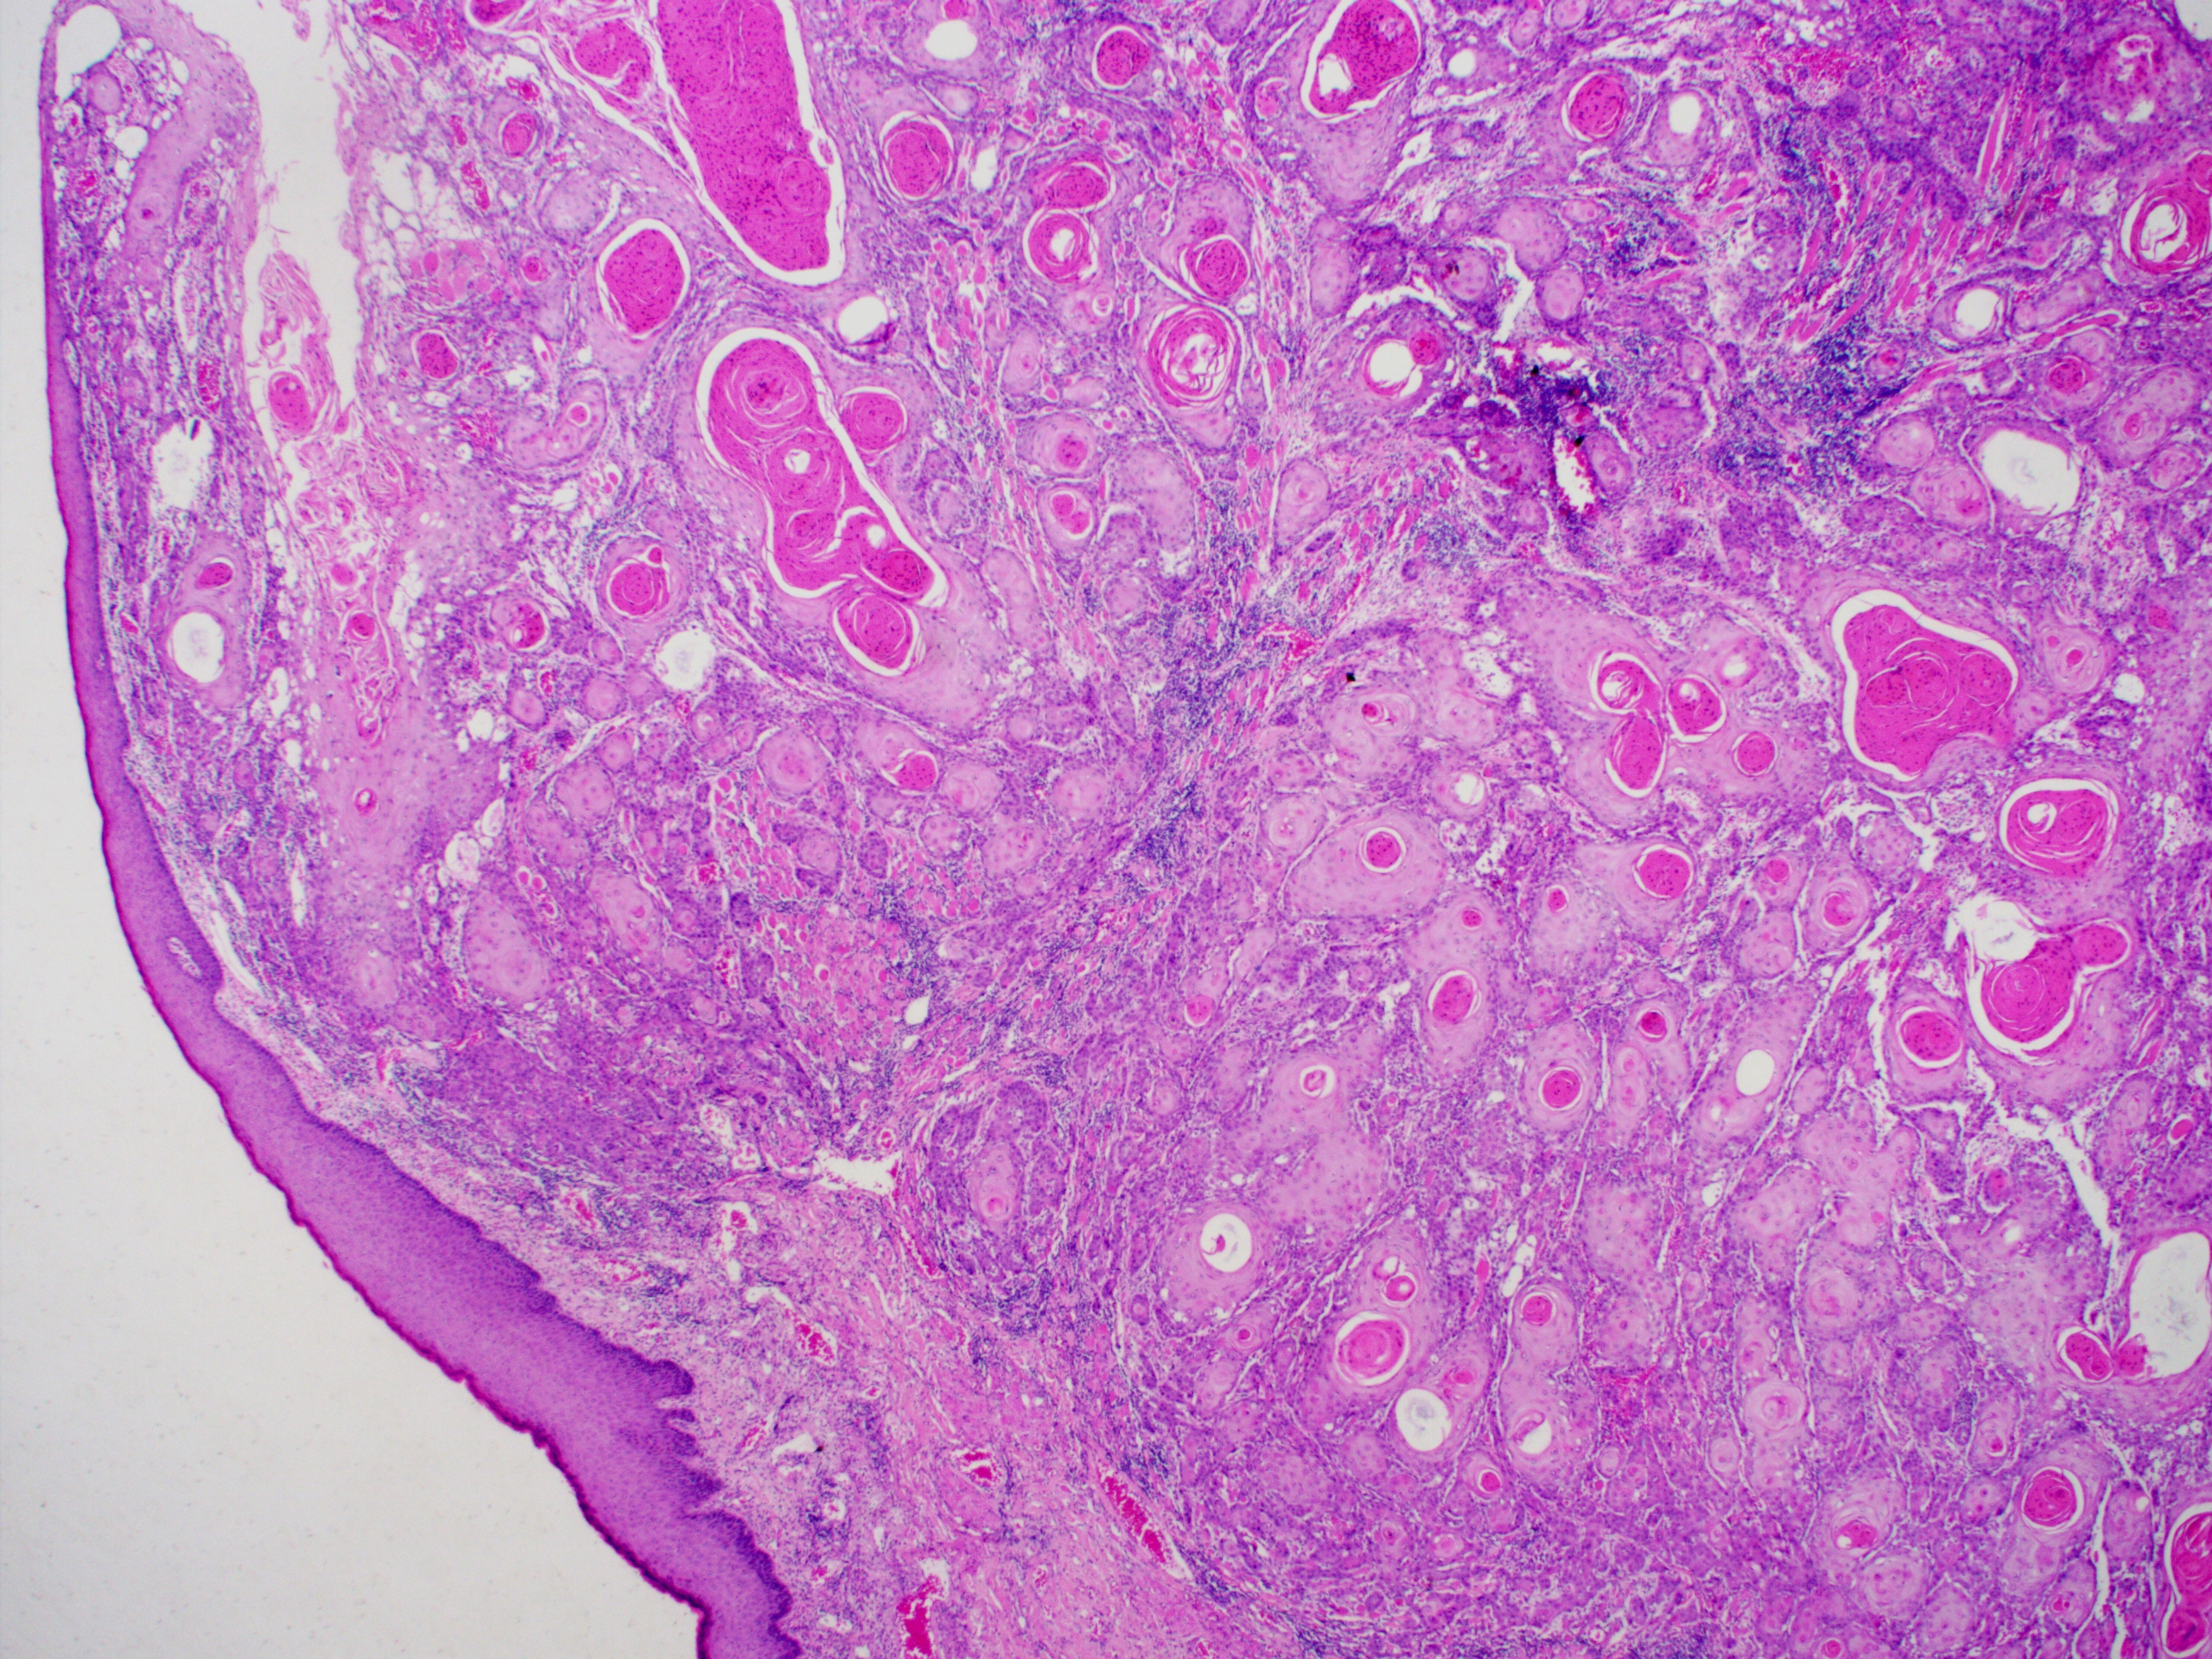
Figure 1. H&E, total magnification 20×.
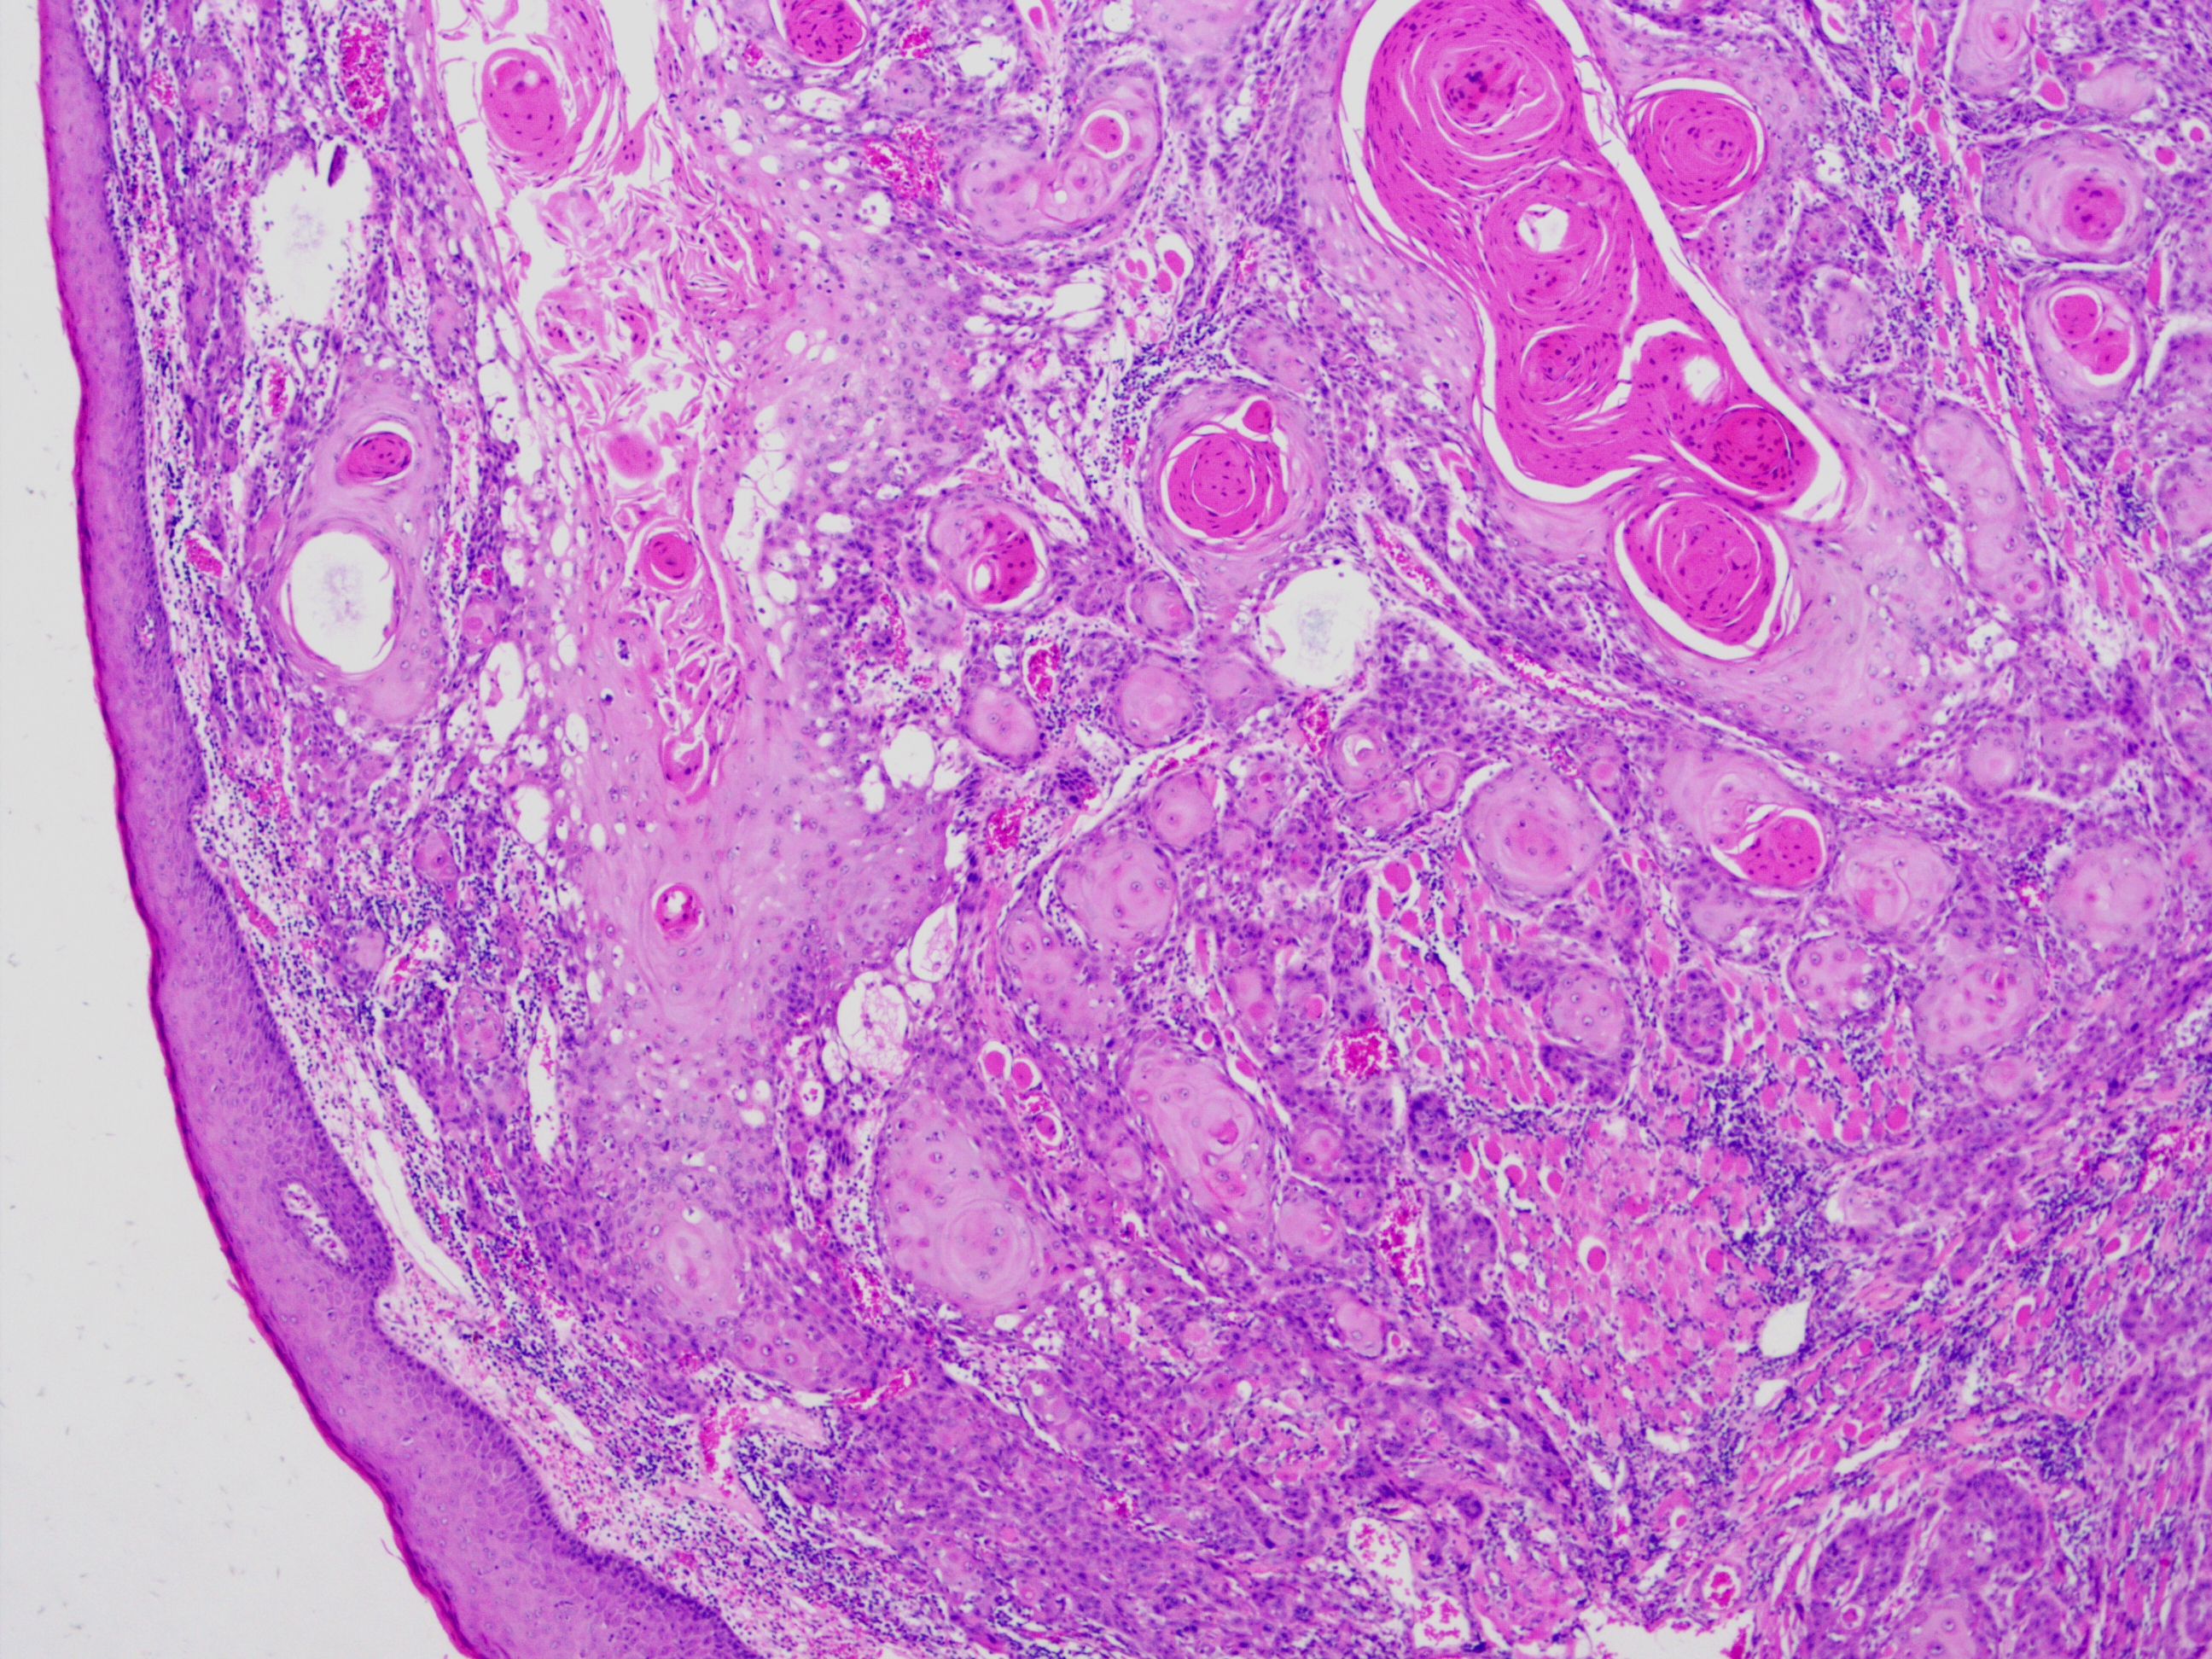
Figure 2. H&E, total magnification 40×.
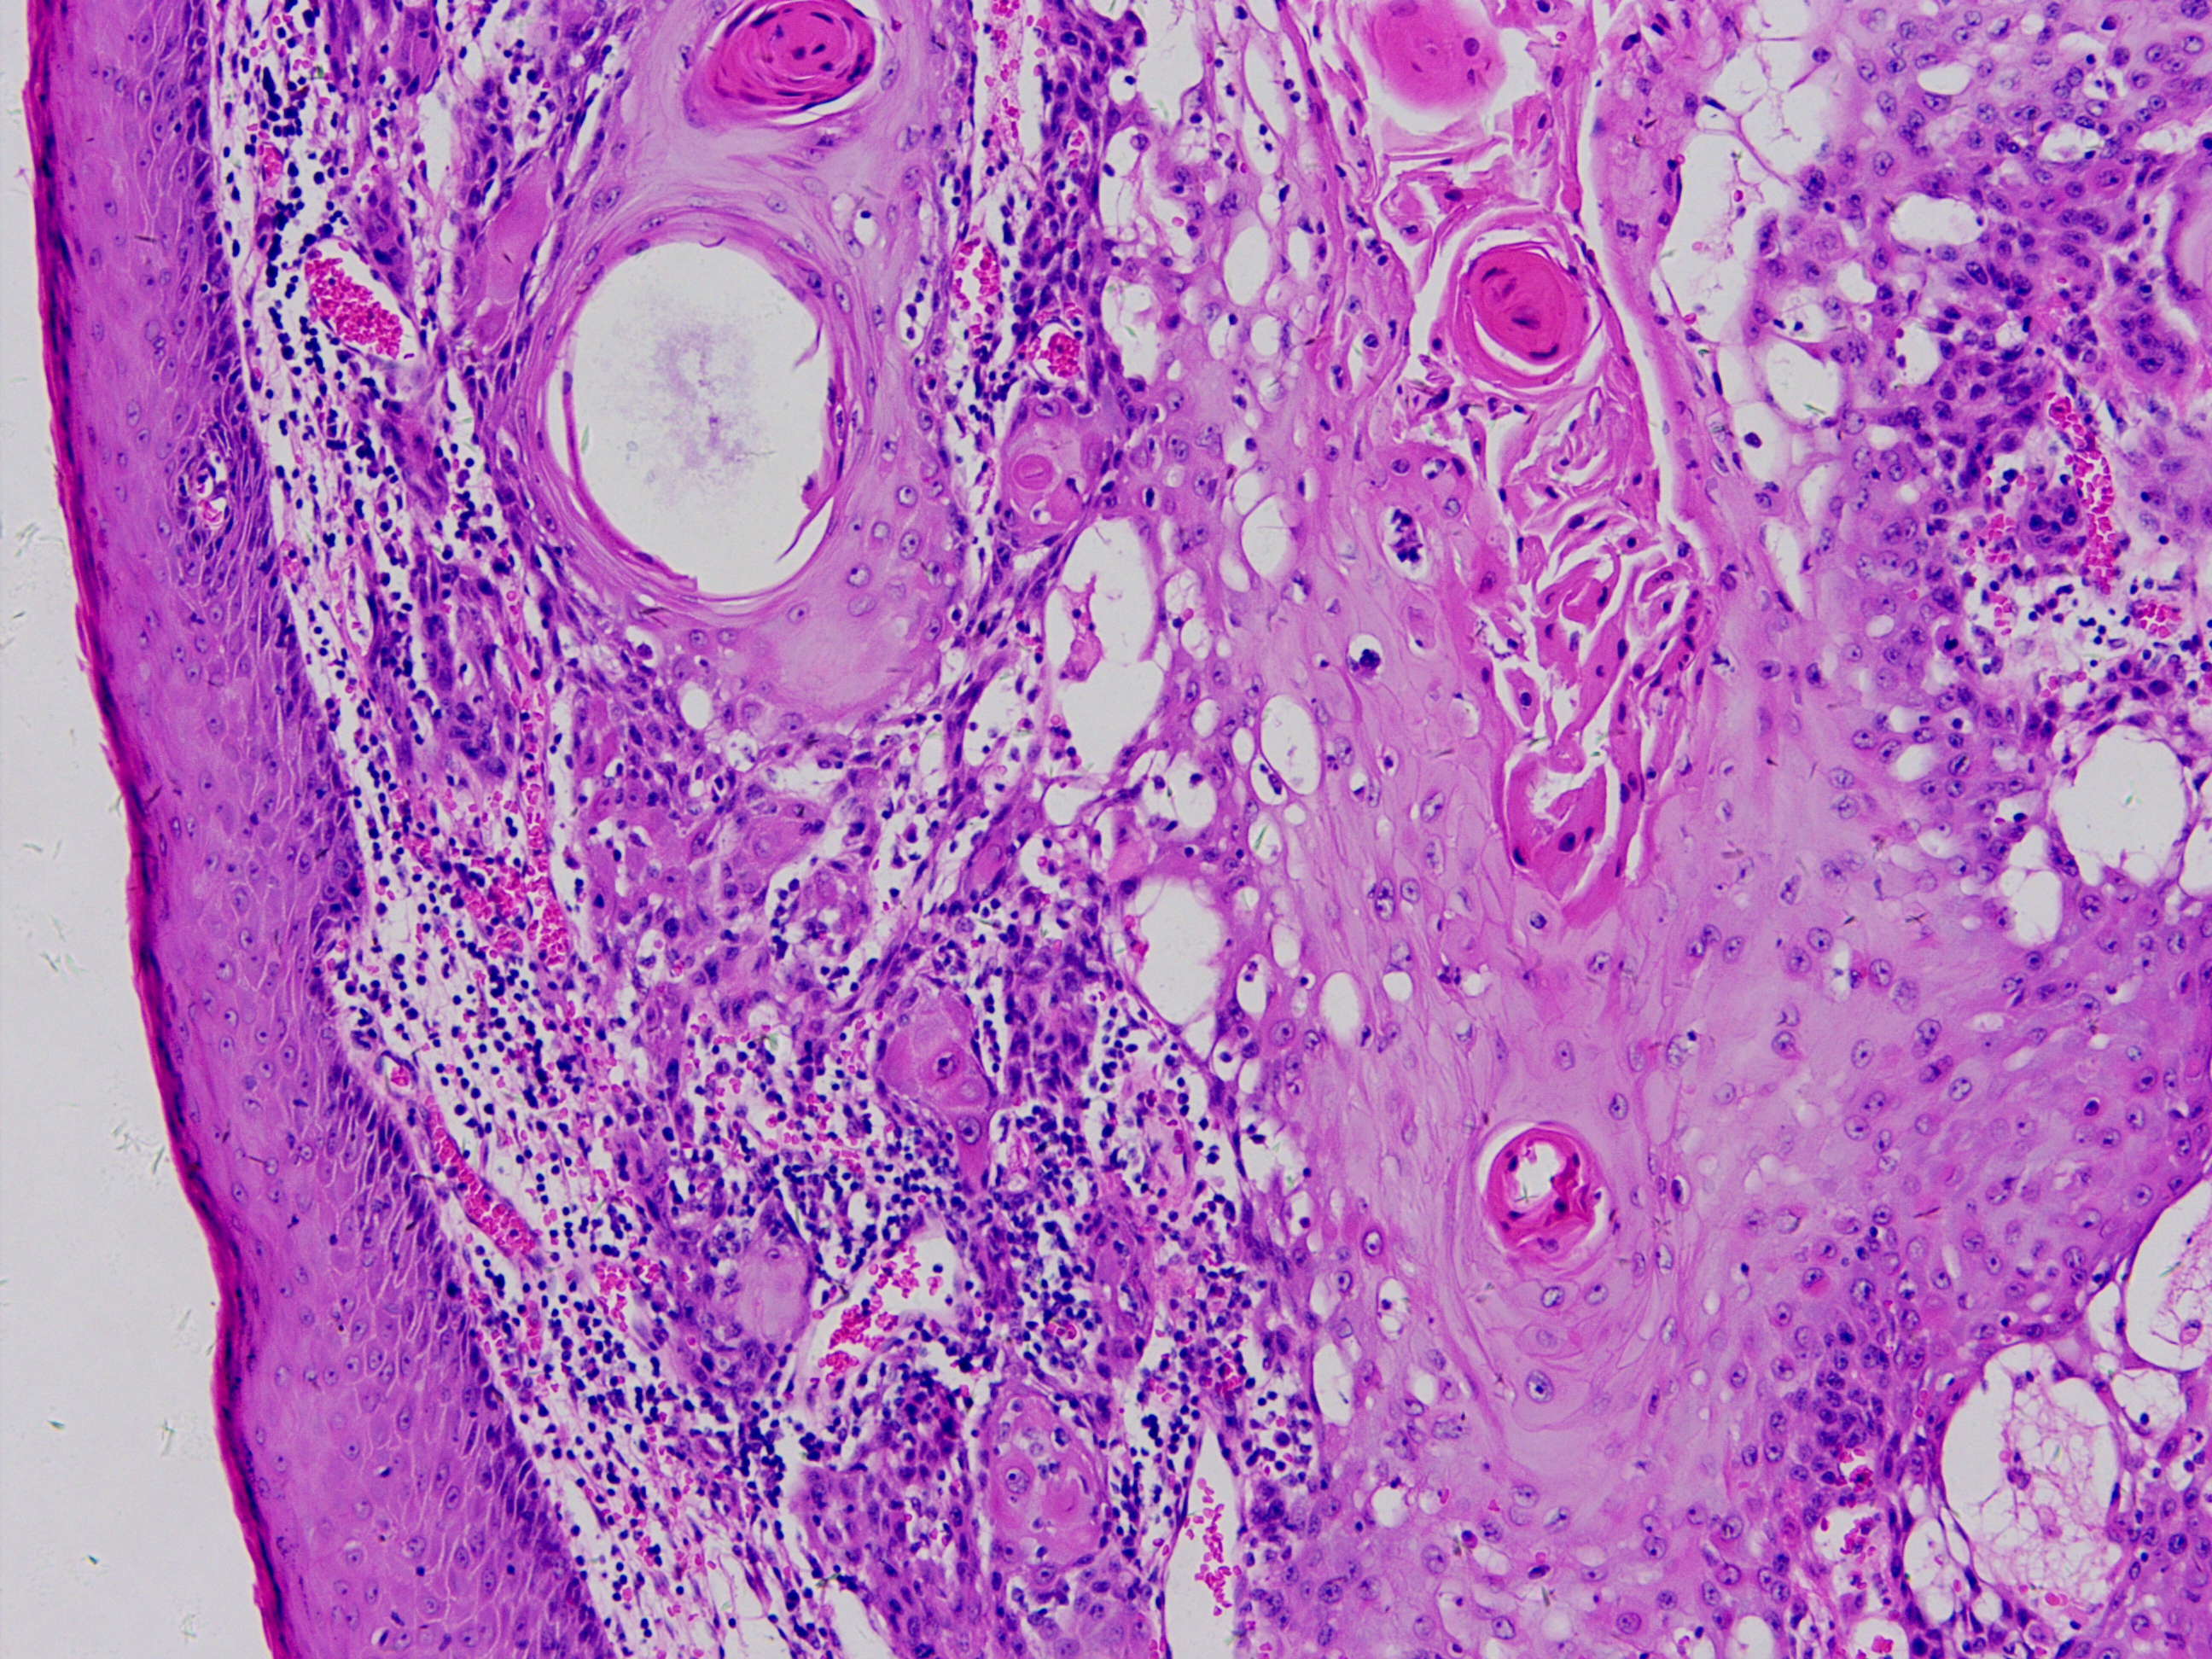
Figure 3. H&E, total magnification 100×.
Hematoxylin and eosin section from the inner cheek, with the lesion photographed through the microscope.
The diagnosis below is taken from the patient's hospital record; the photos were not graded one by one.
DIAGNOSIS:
Squamous cell carcinoma (SCC), well differentiated.